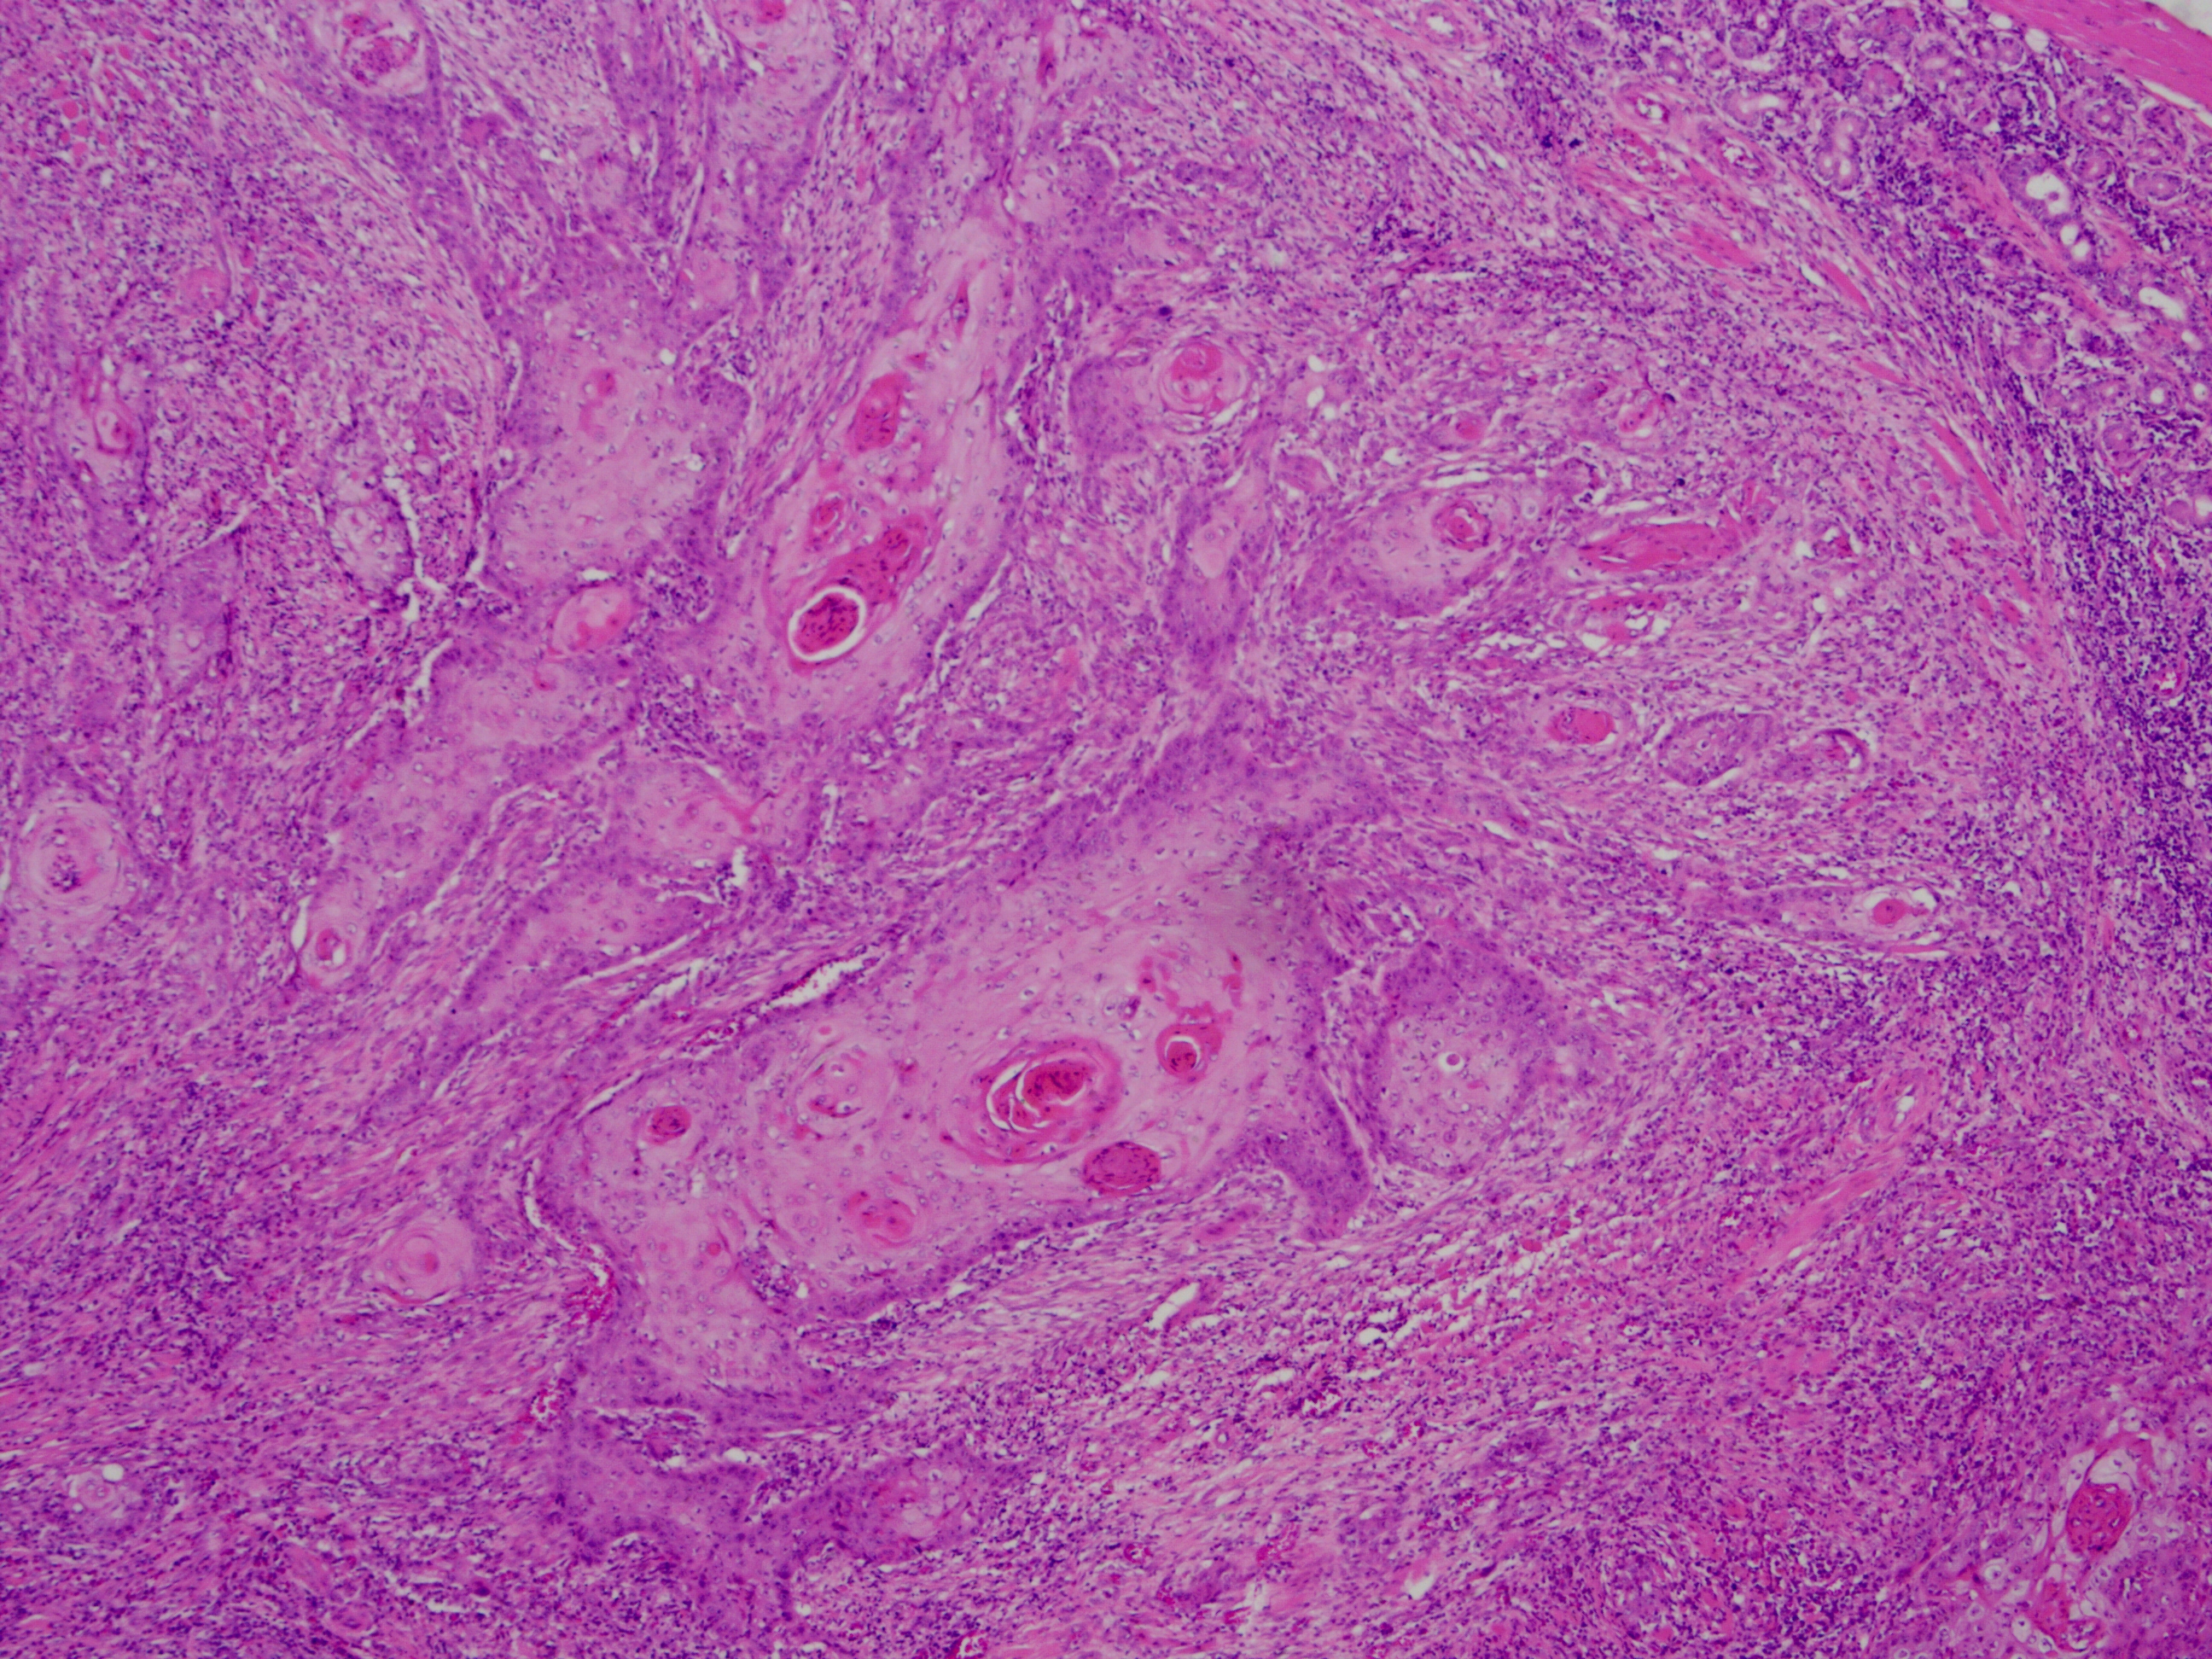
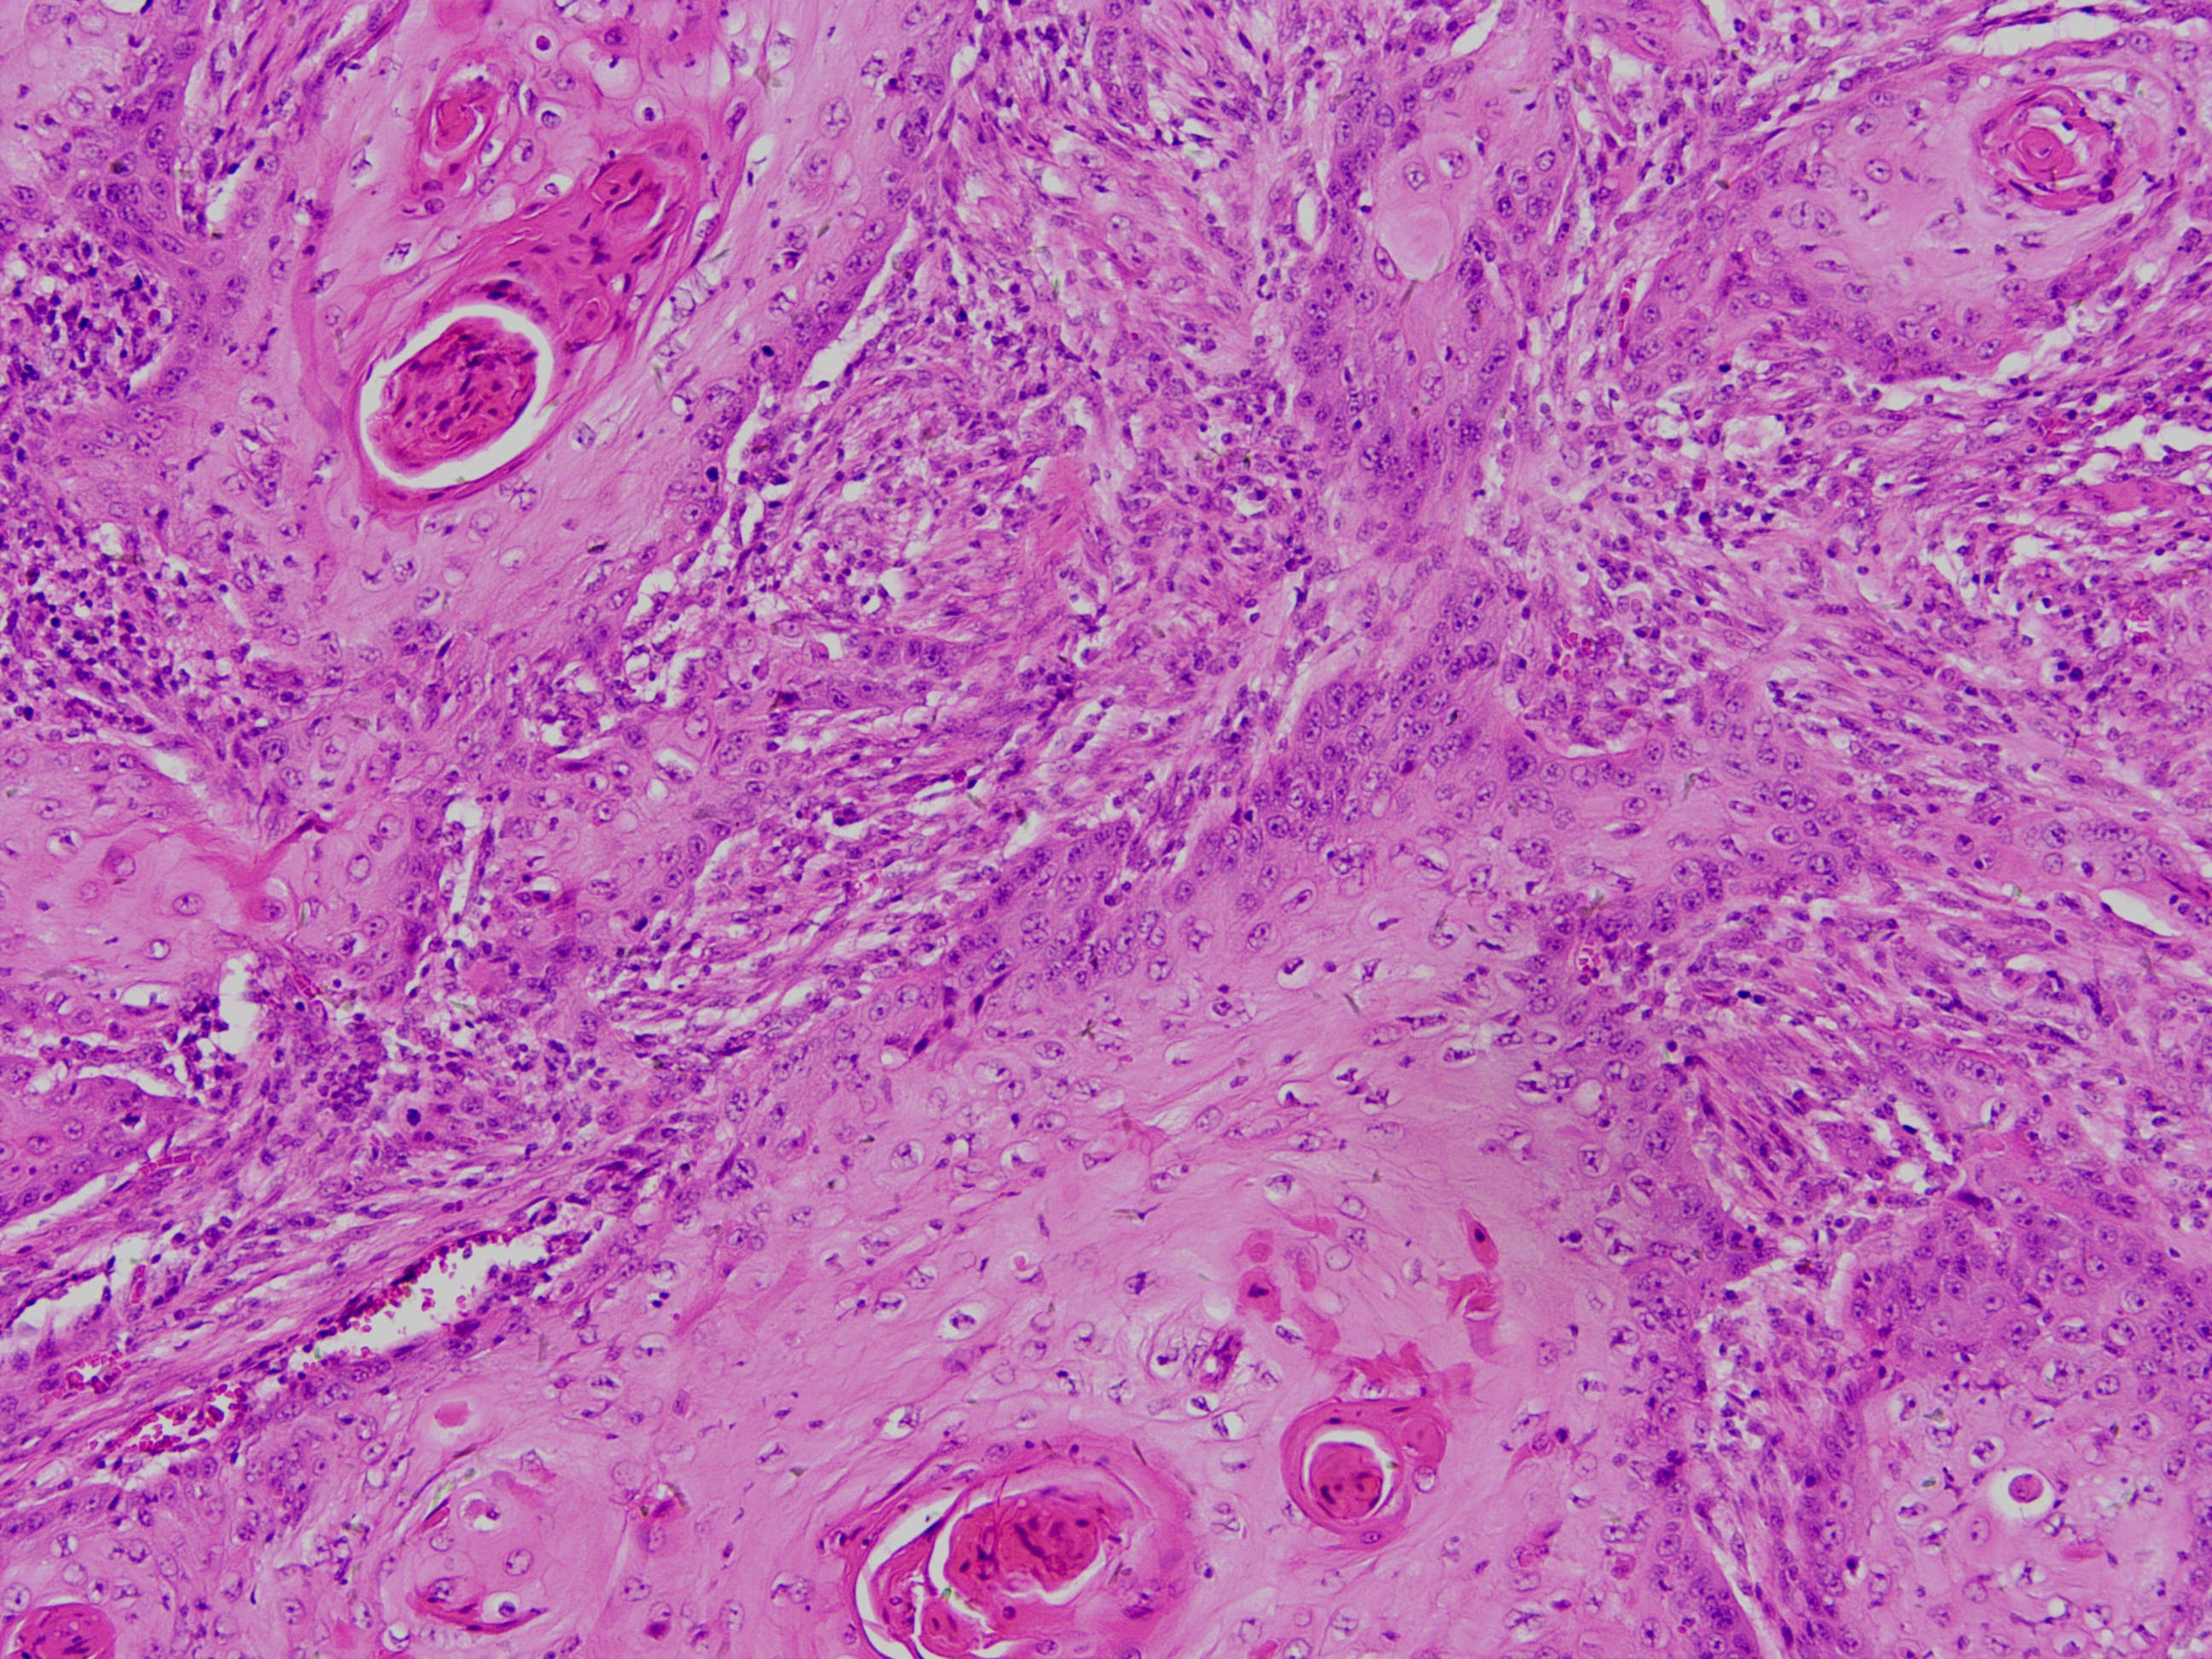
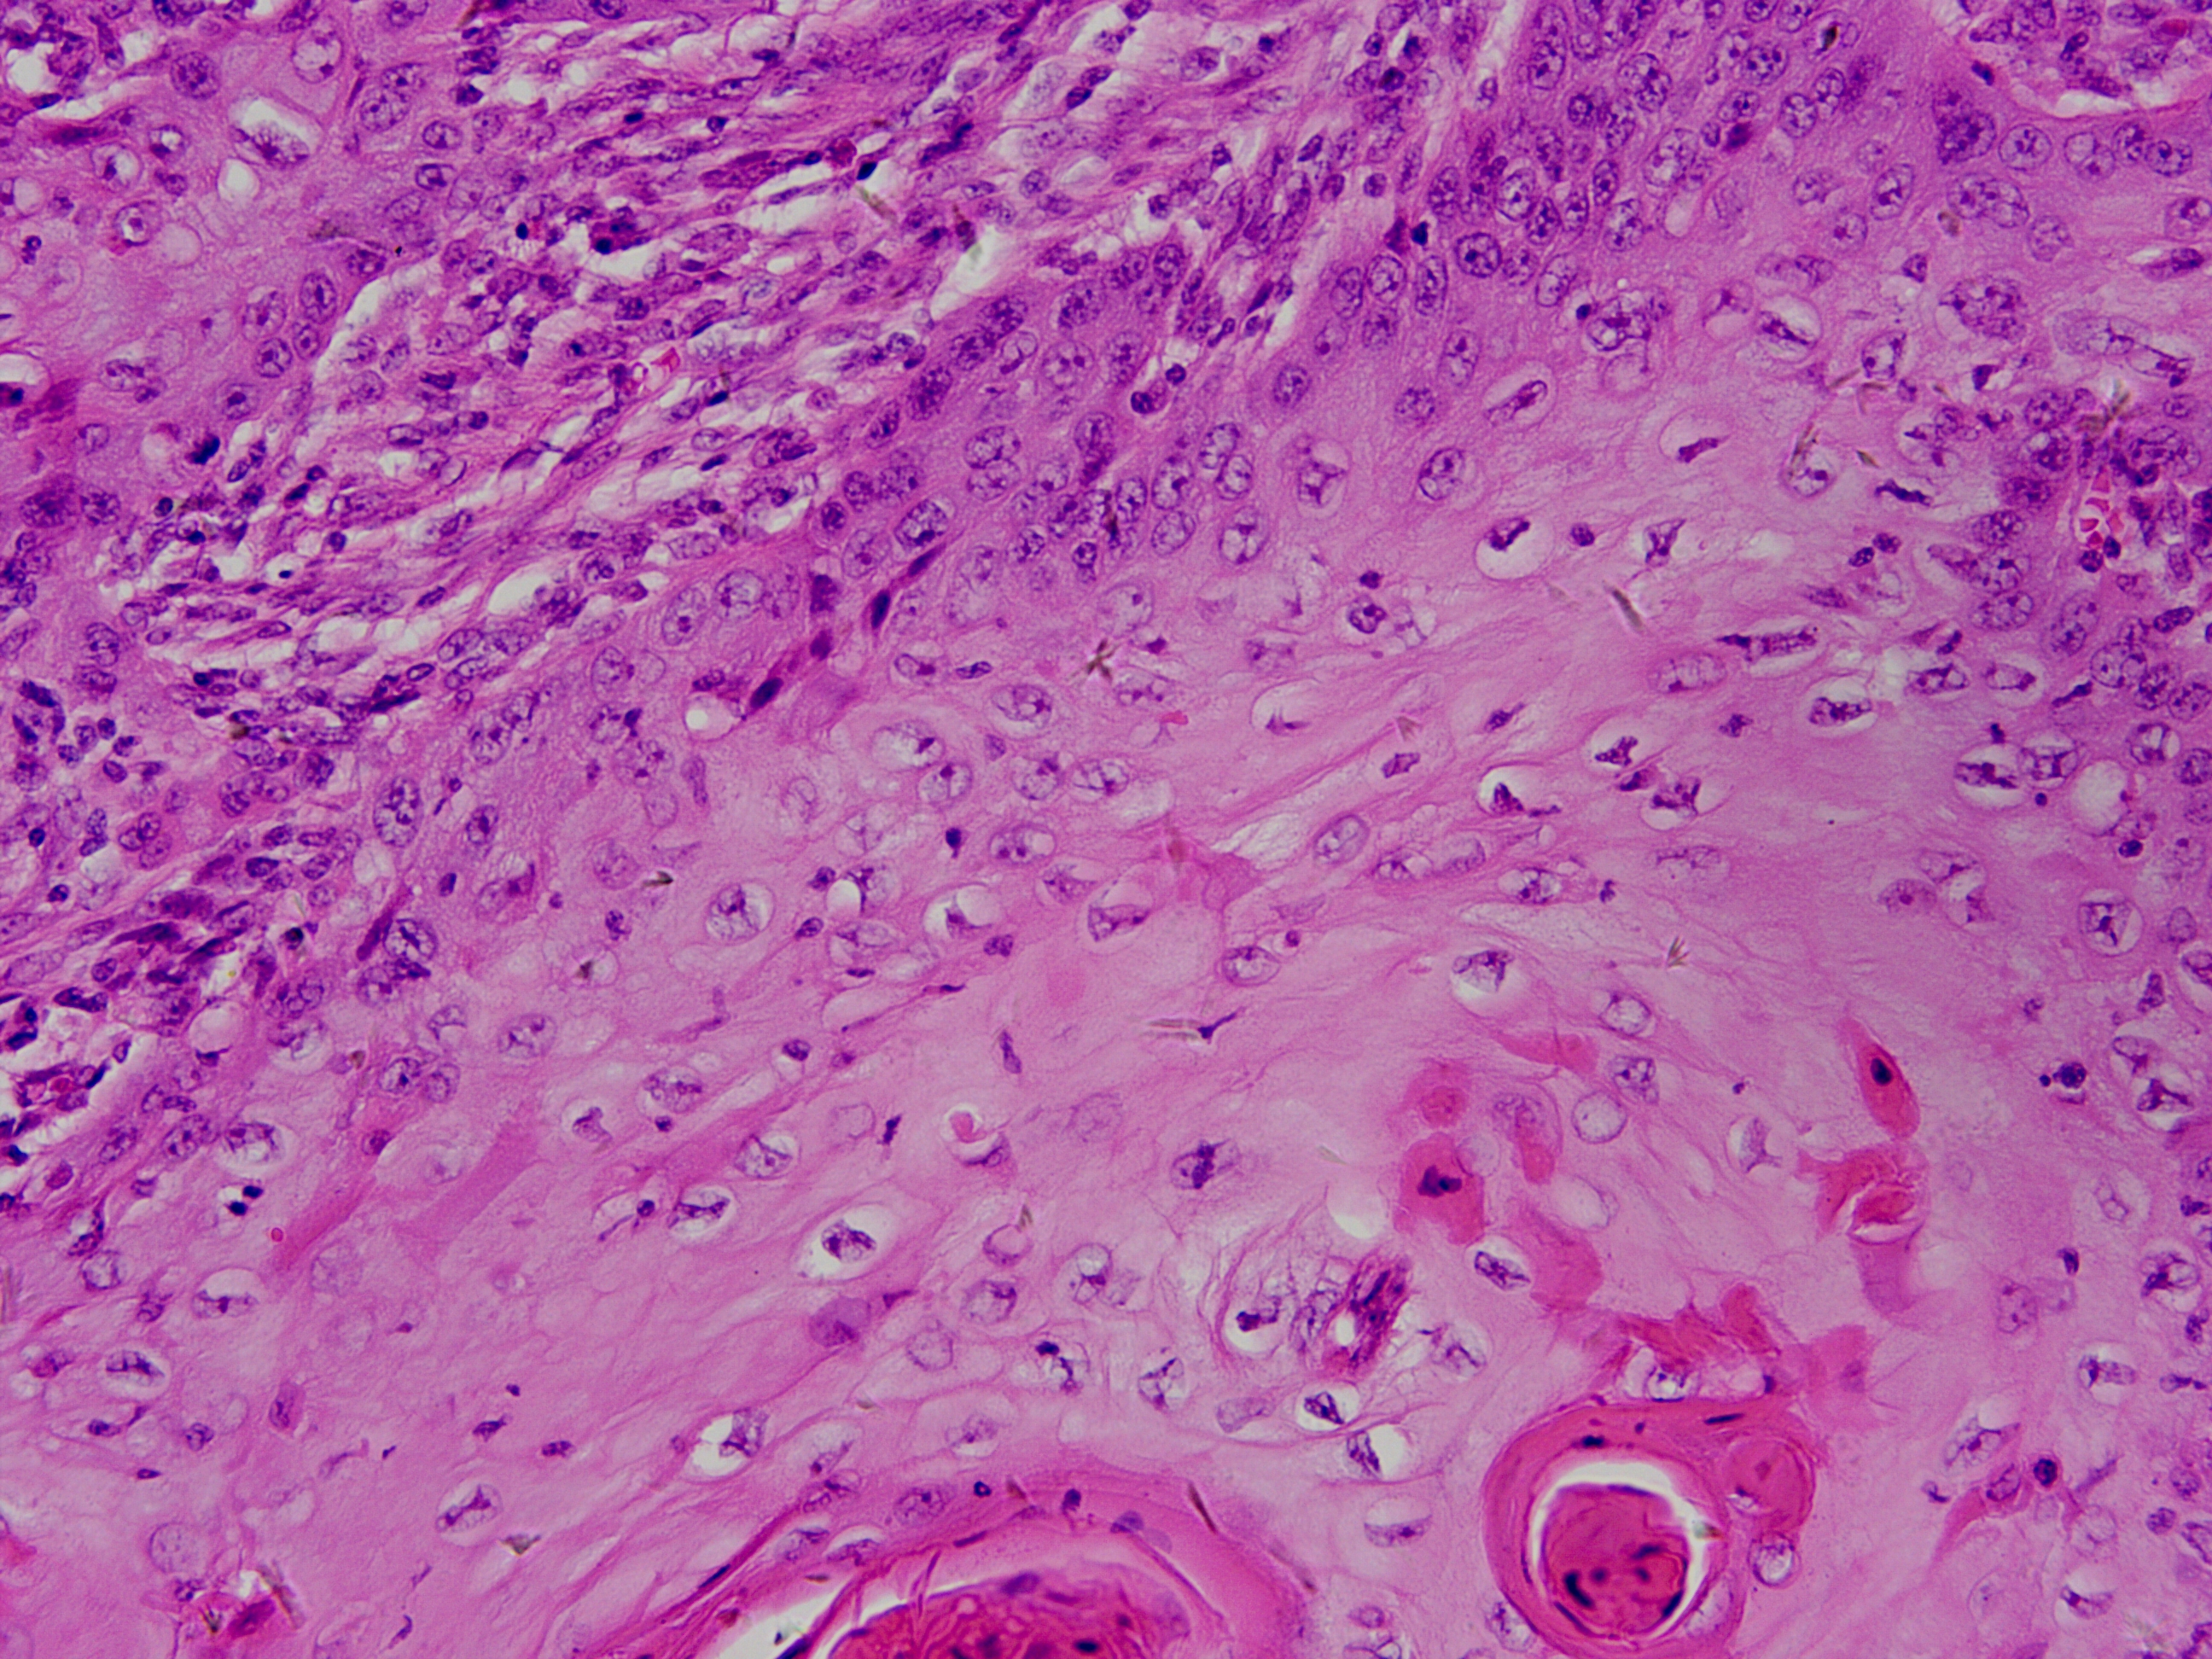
H&E section from the gingiva or jaw showing the center of the lesion at ×40, ×100 and ×200, in that order.
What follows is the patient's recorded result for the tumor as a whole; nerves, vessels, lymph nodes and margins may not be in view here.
{
  "diagnosis": "squamous cell carcinoma",
  "differentiation": "well differentiated",
  "recorded_in_chart": {
    "vascular_invasion": false,
    "perineural_invasion": false,
    "lymph_node_metastasis": false,
    "surgical_margin": "clear of tumor"
  }
}